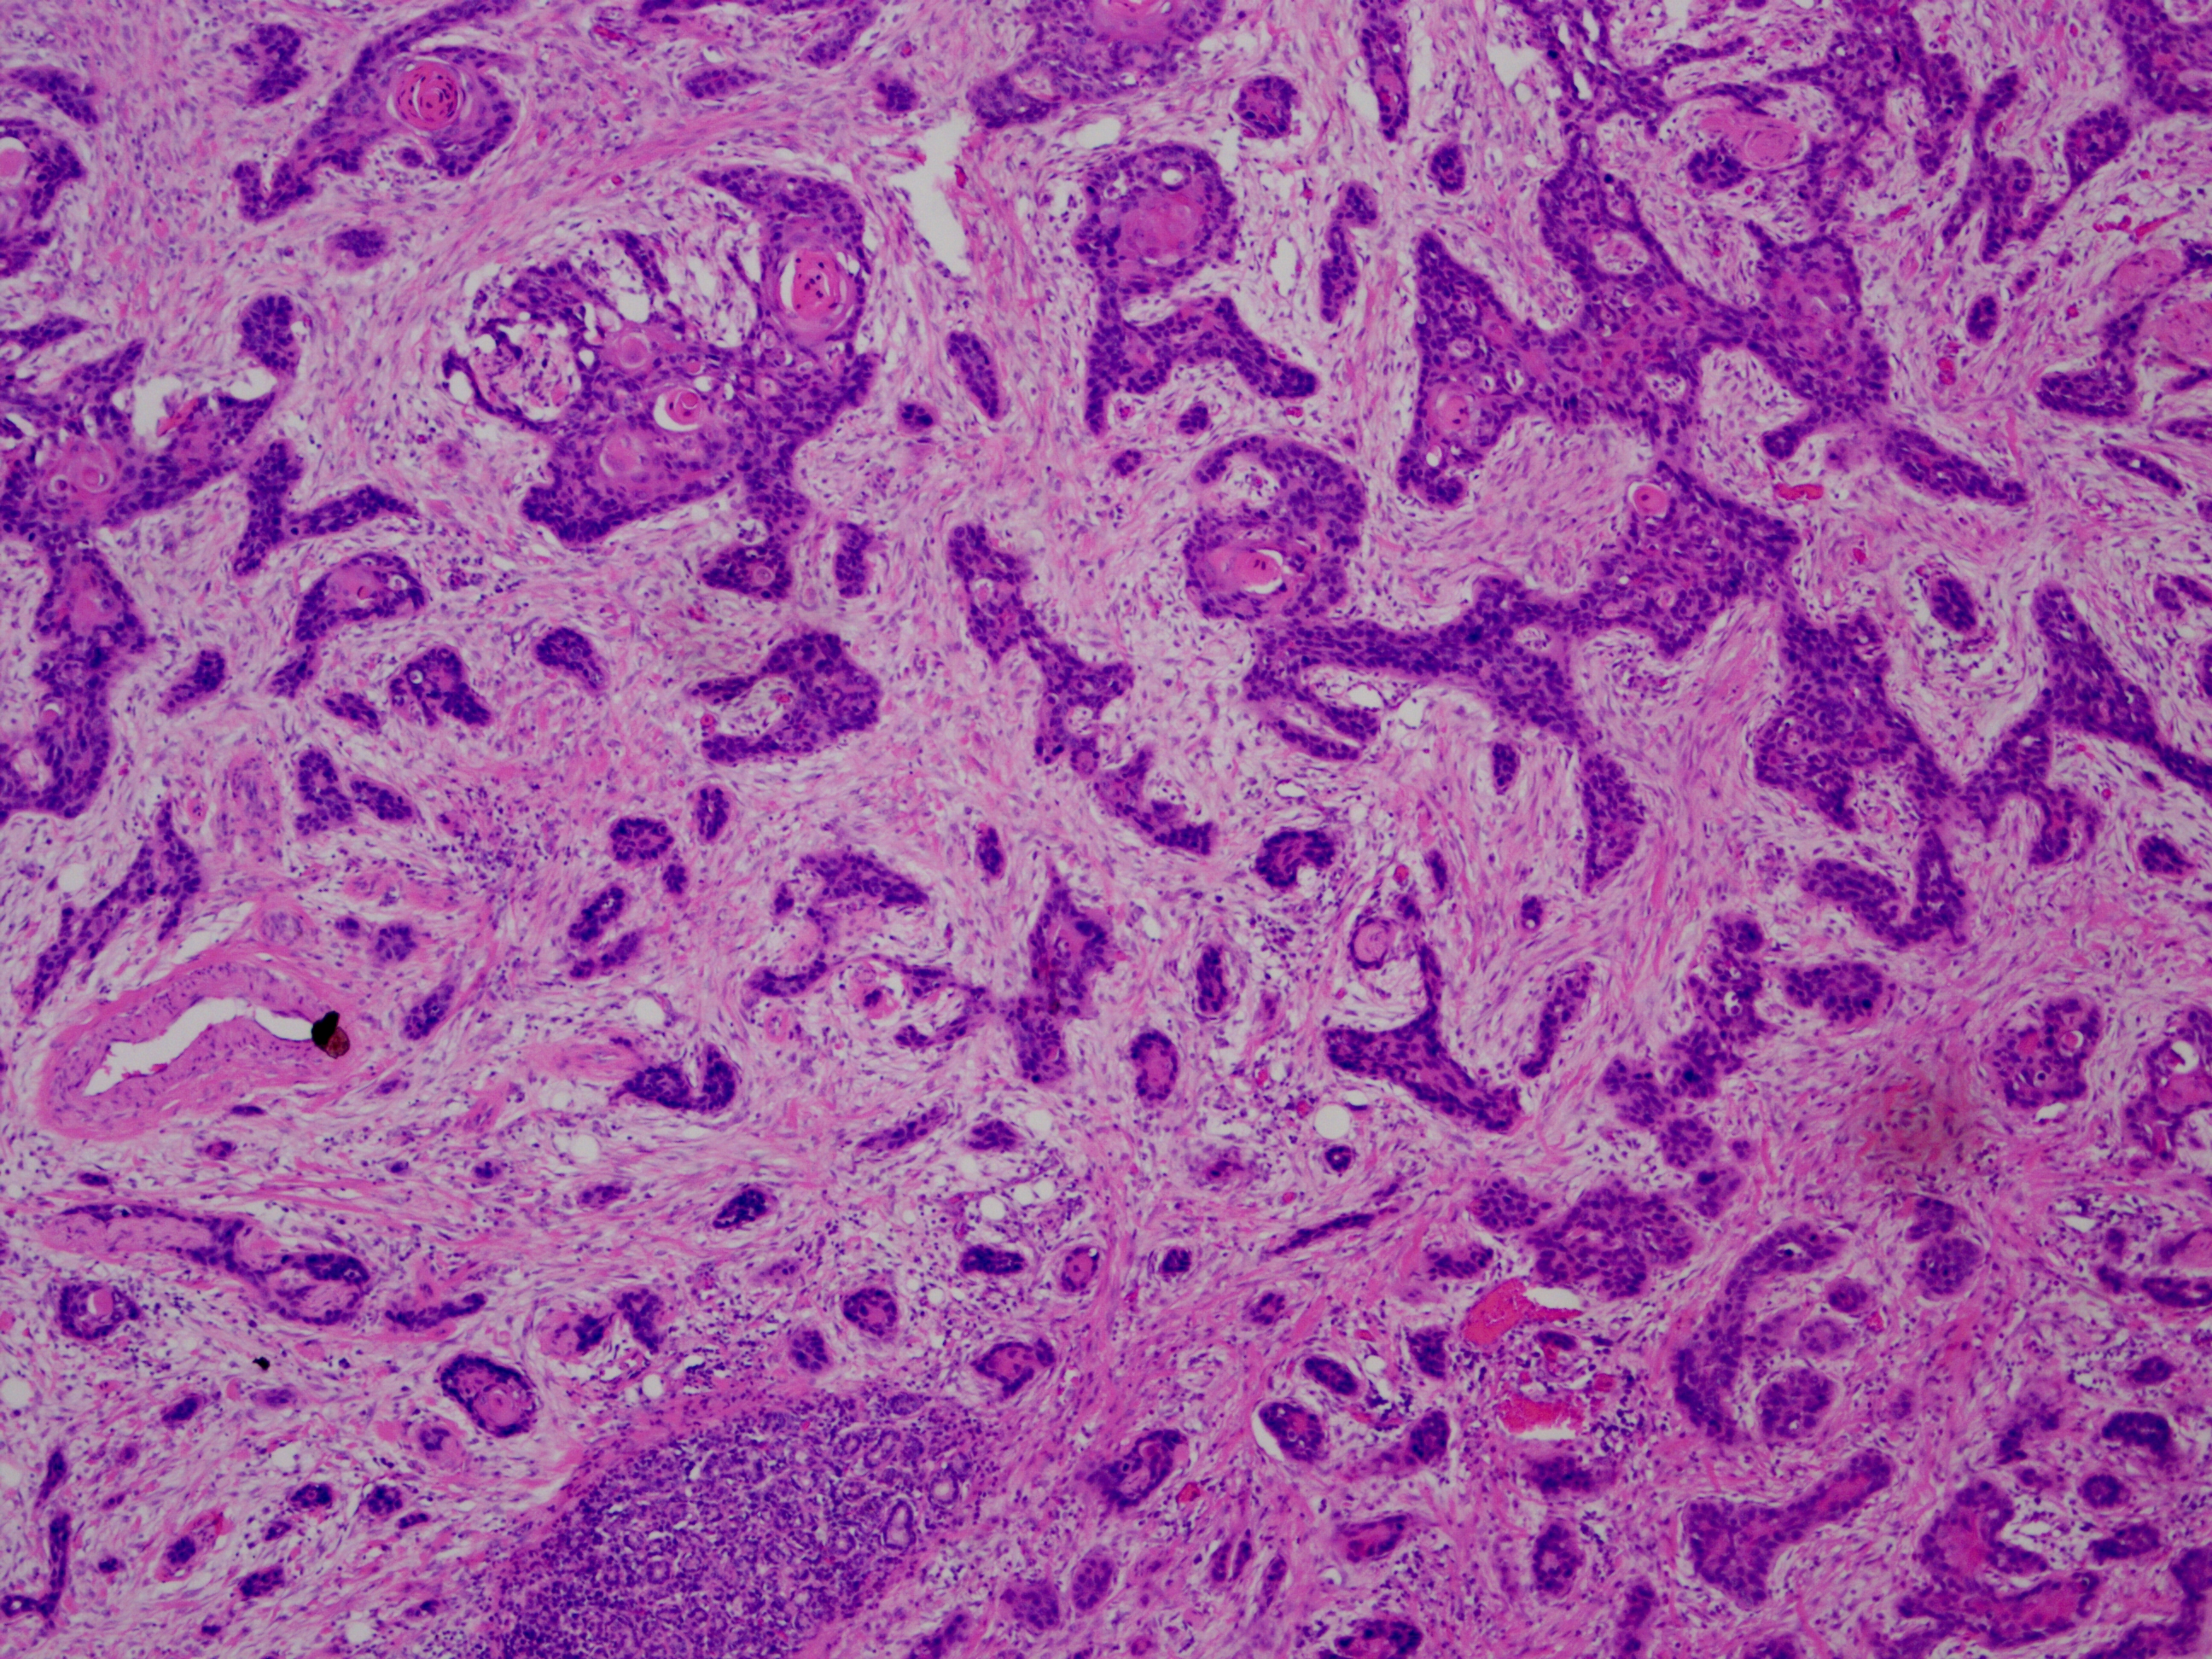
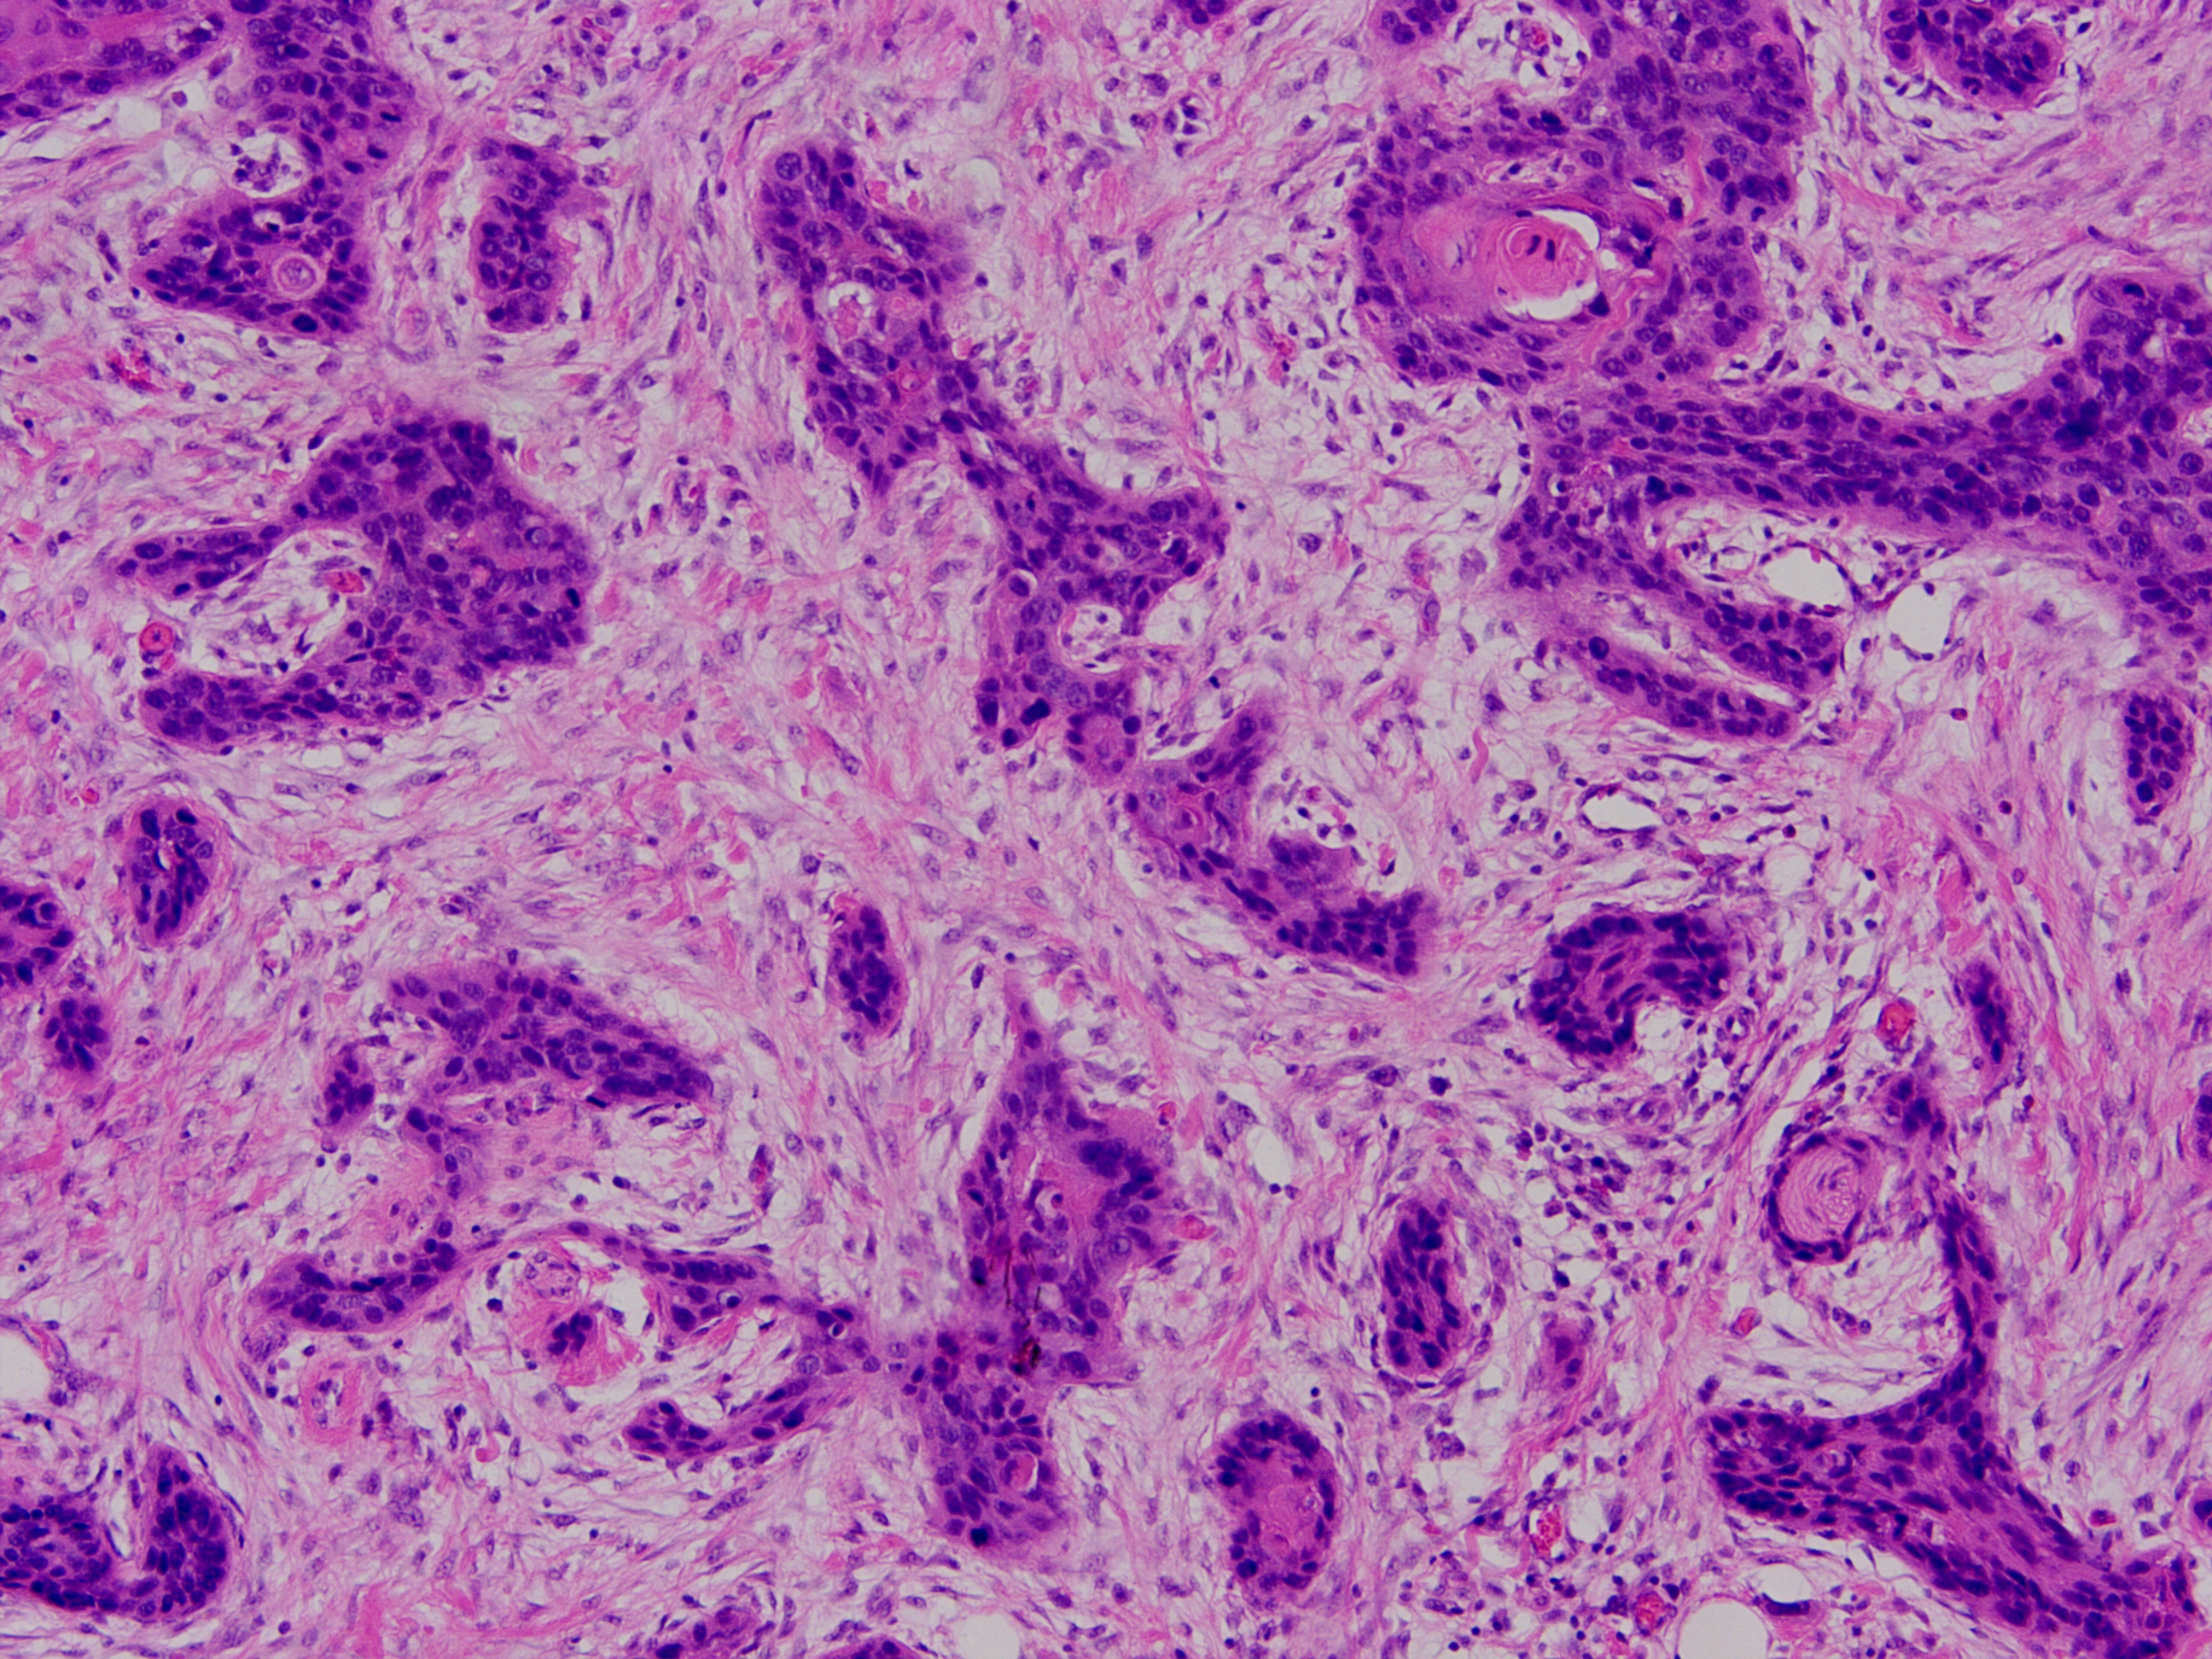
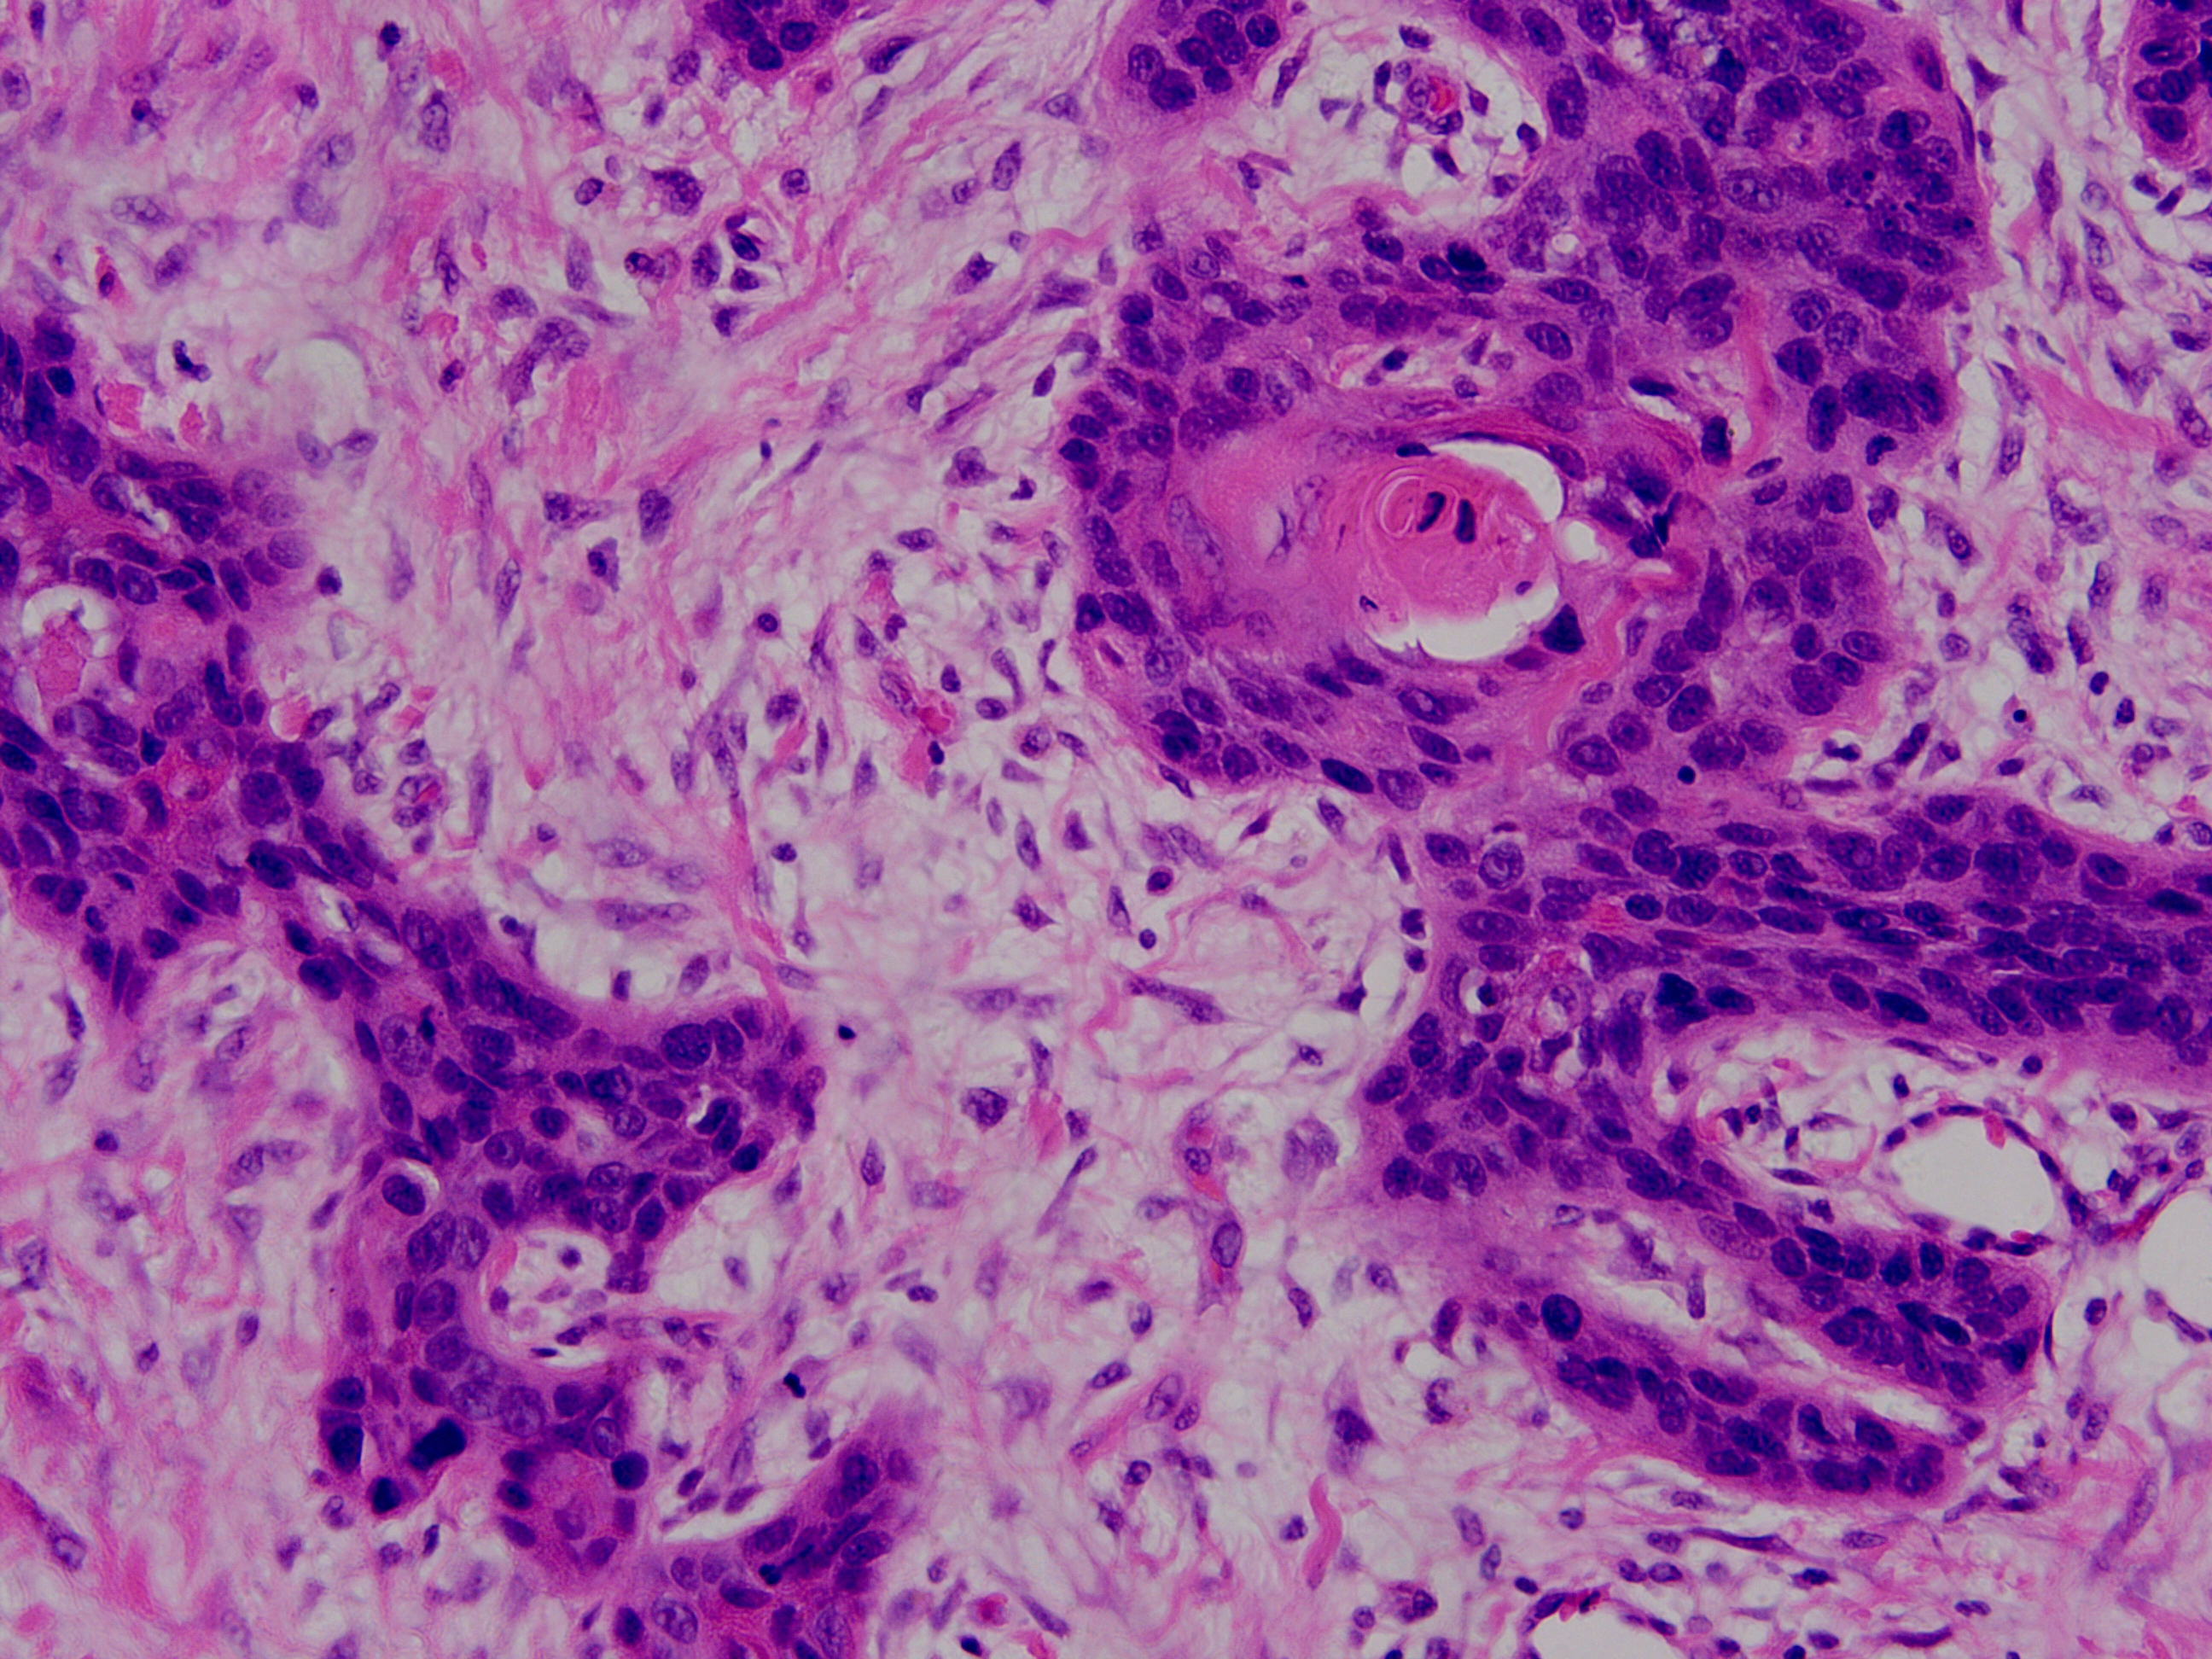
Three views of one area at ×40, ×100 and ×200, in that order: a lesion removed from the floor of the mouth, stained with H&E, showing the central part of the tumor.
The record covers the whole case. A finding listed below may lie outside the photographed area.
Diagnosis: oral squamous cell carcinoma
Histologic grade: moderately differentiated
Intravascular tumor emboli: none recorded
Perineural invasion: yes
Regional lymph node metastasis: none recorded
Resection margin: clear of tumor